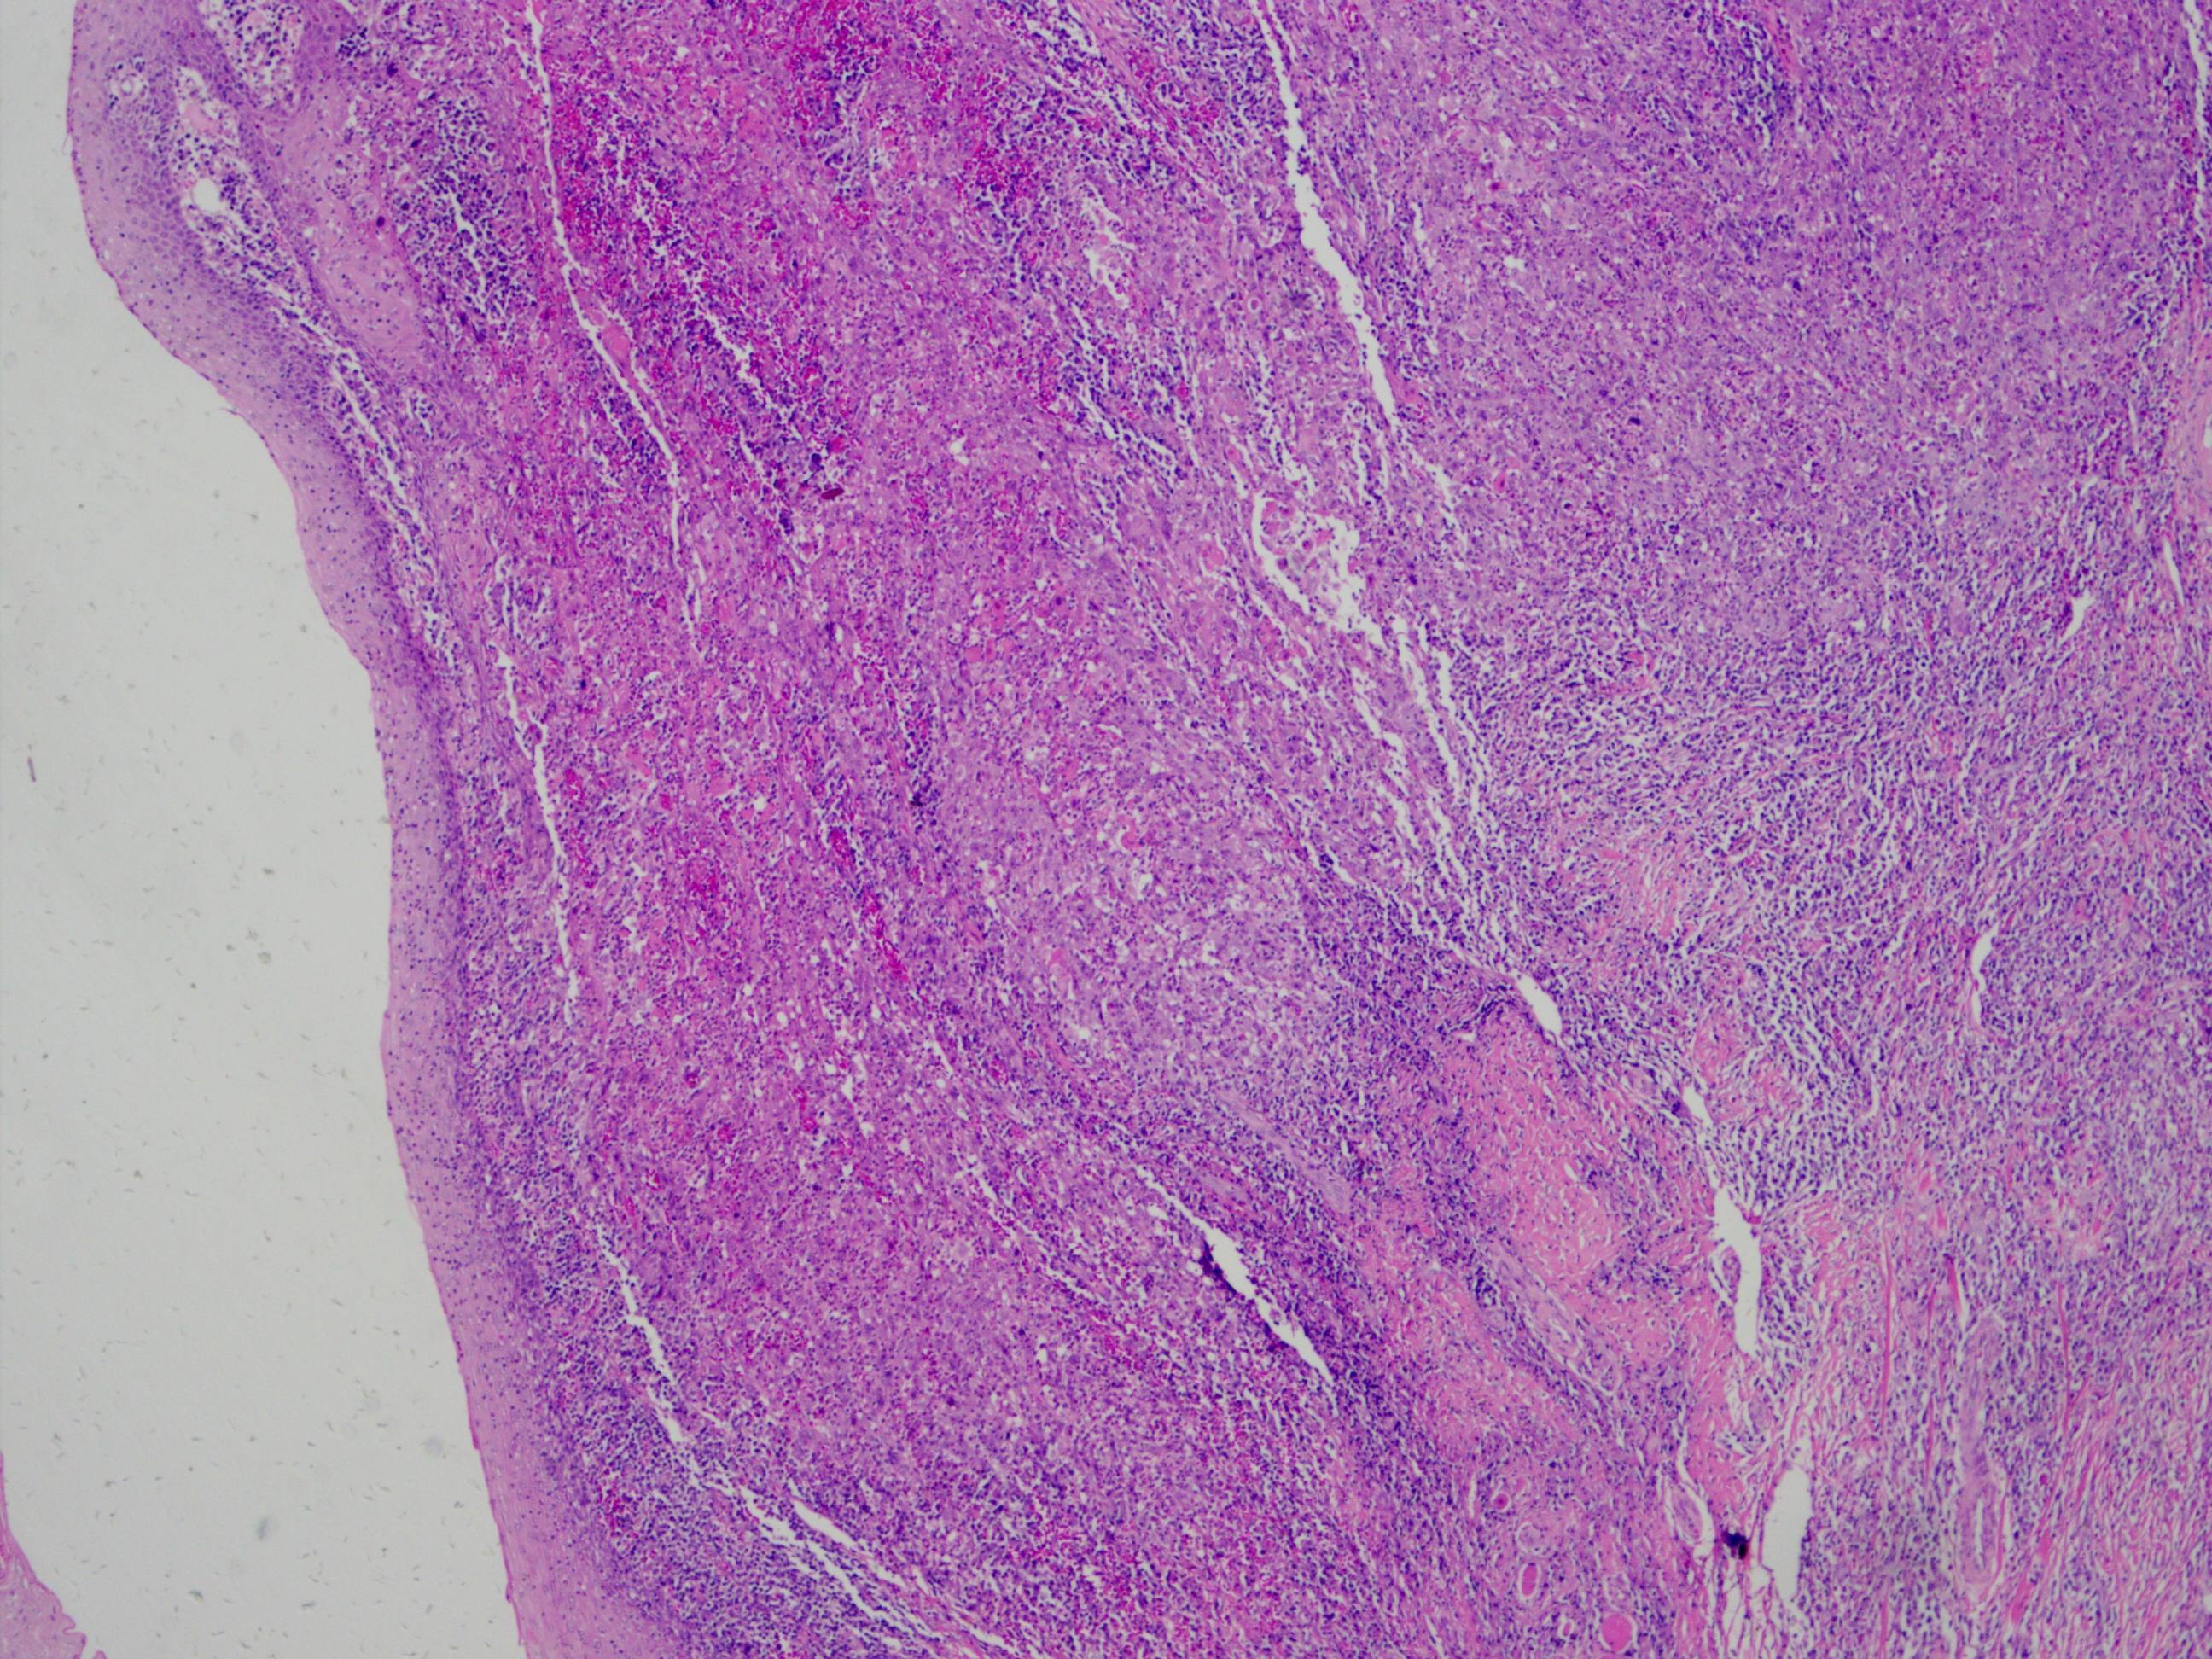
View 1: total magnification 40×.
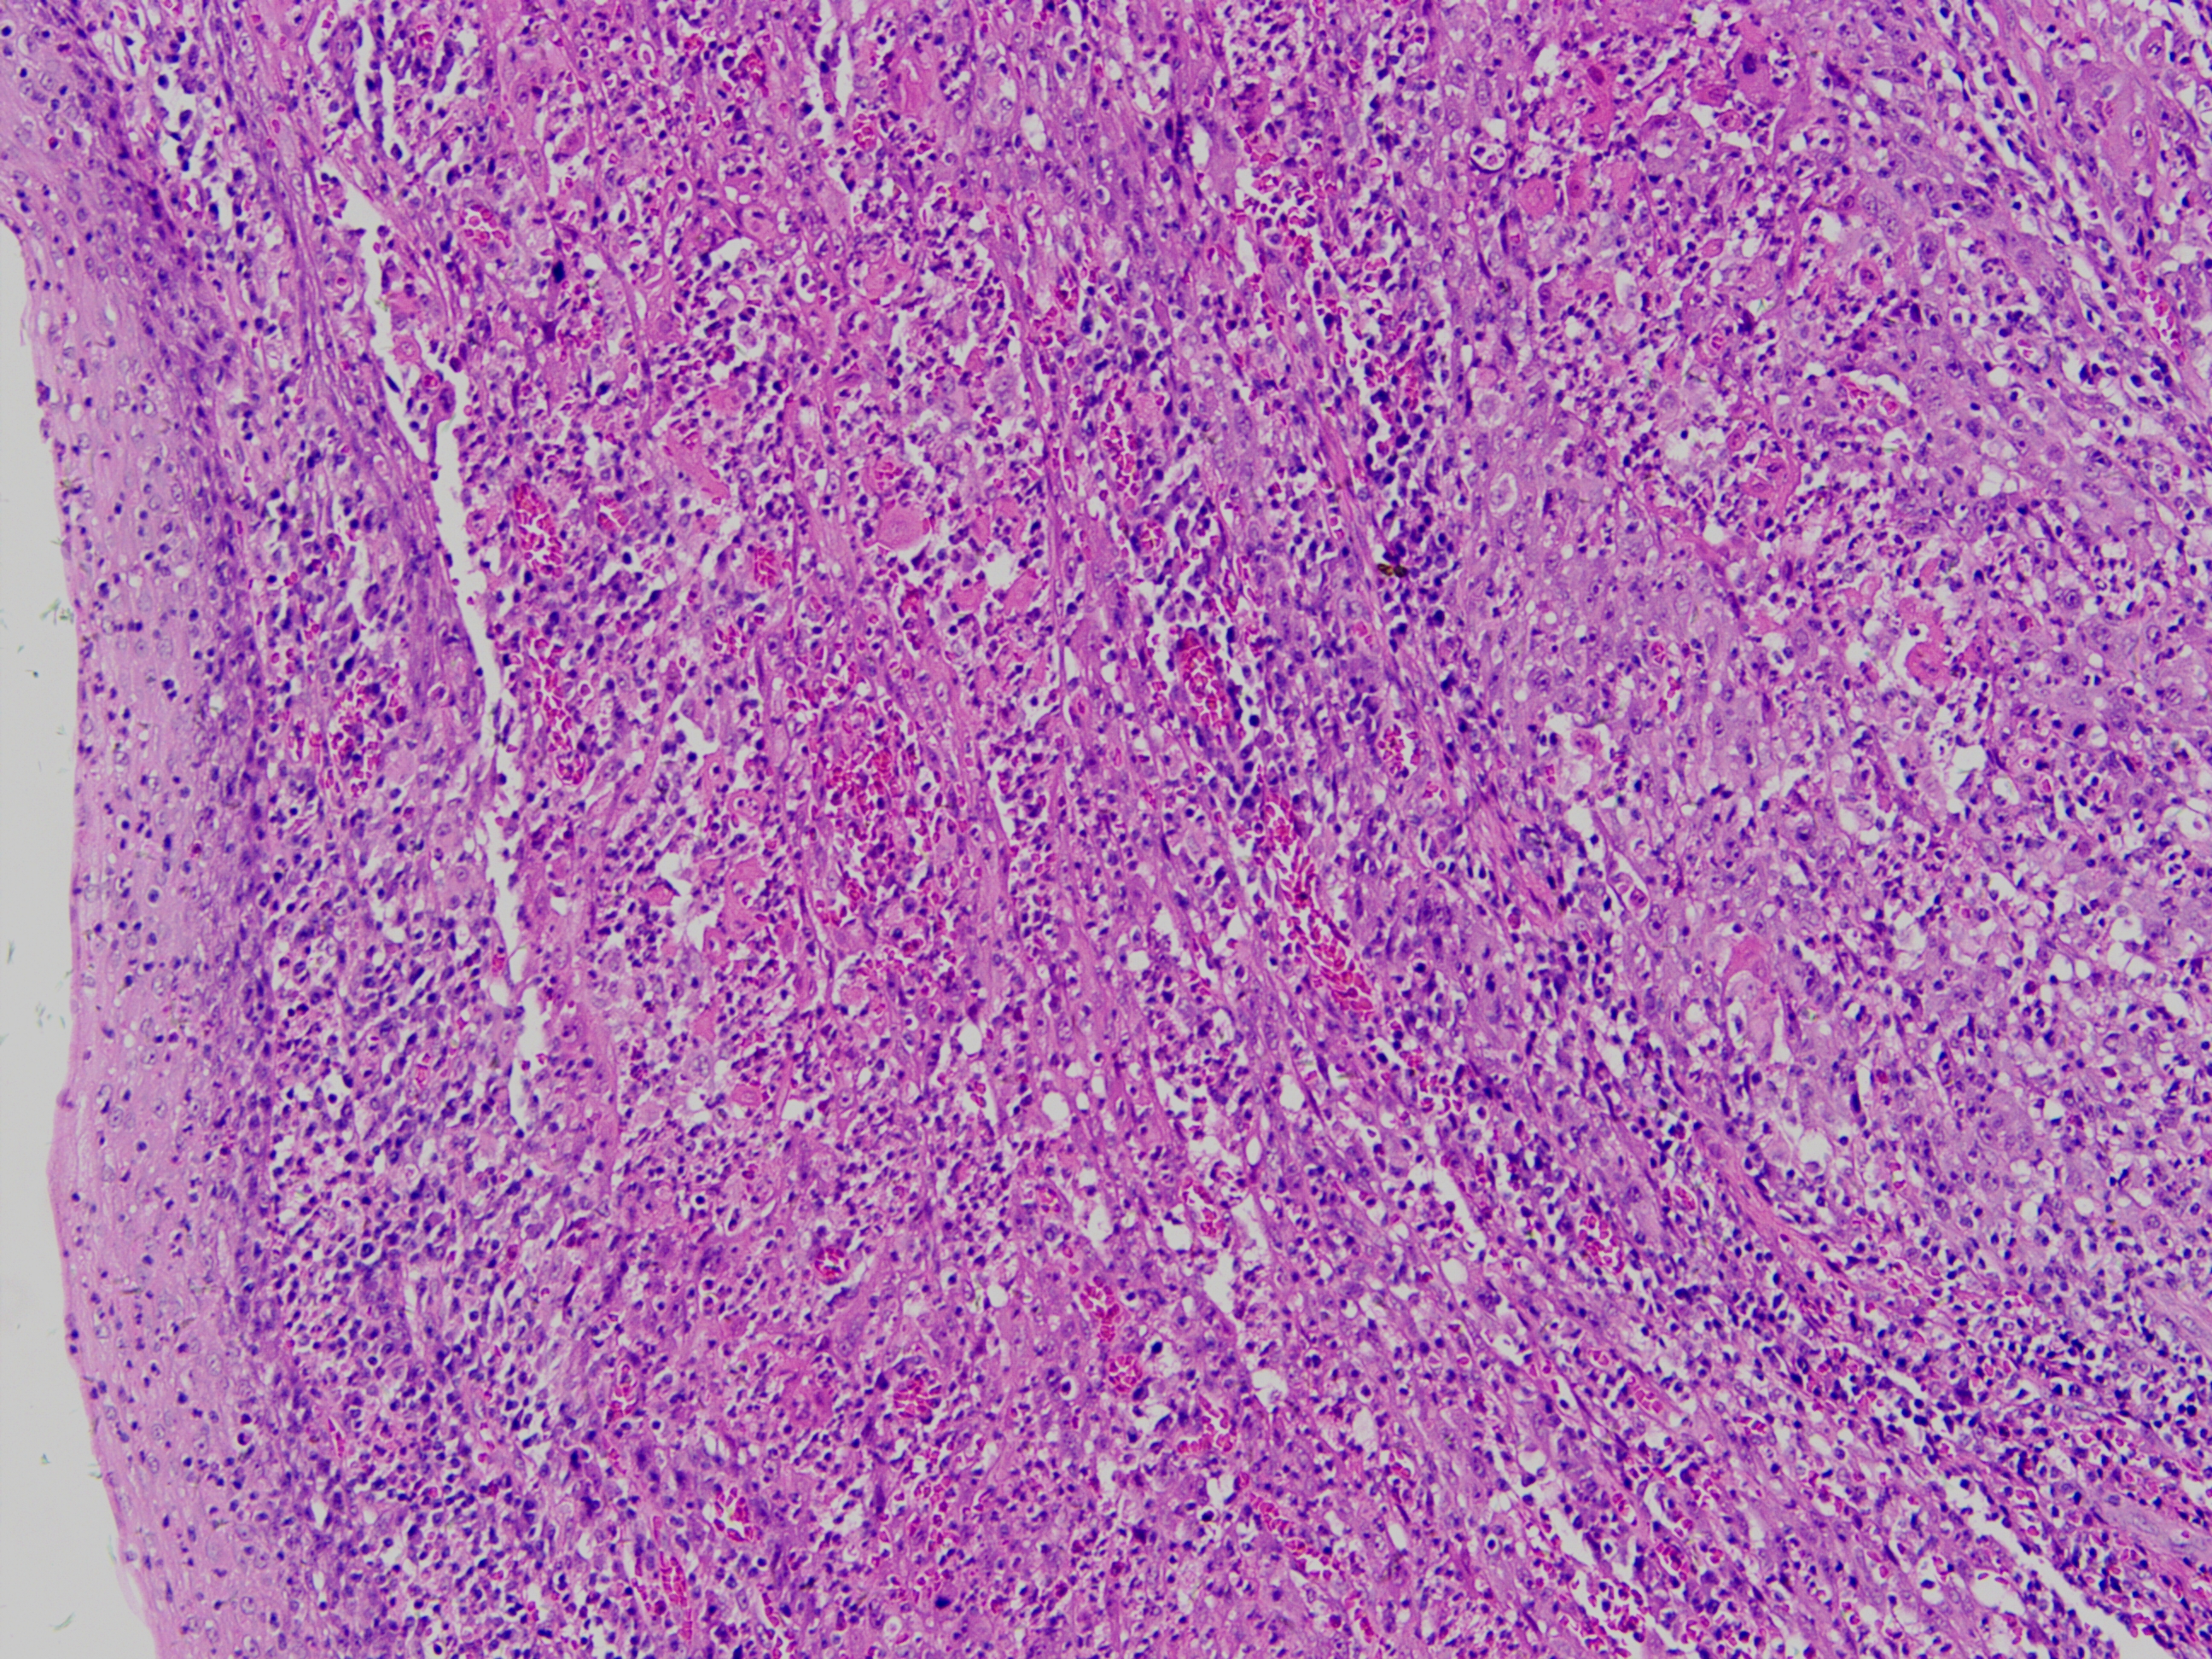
View 2: total magnification 100×.
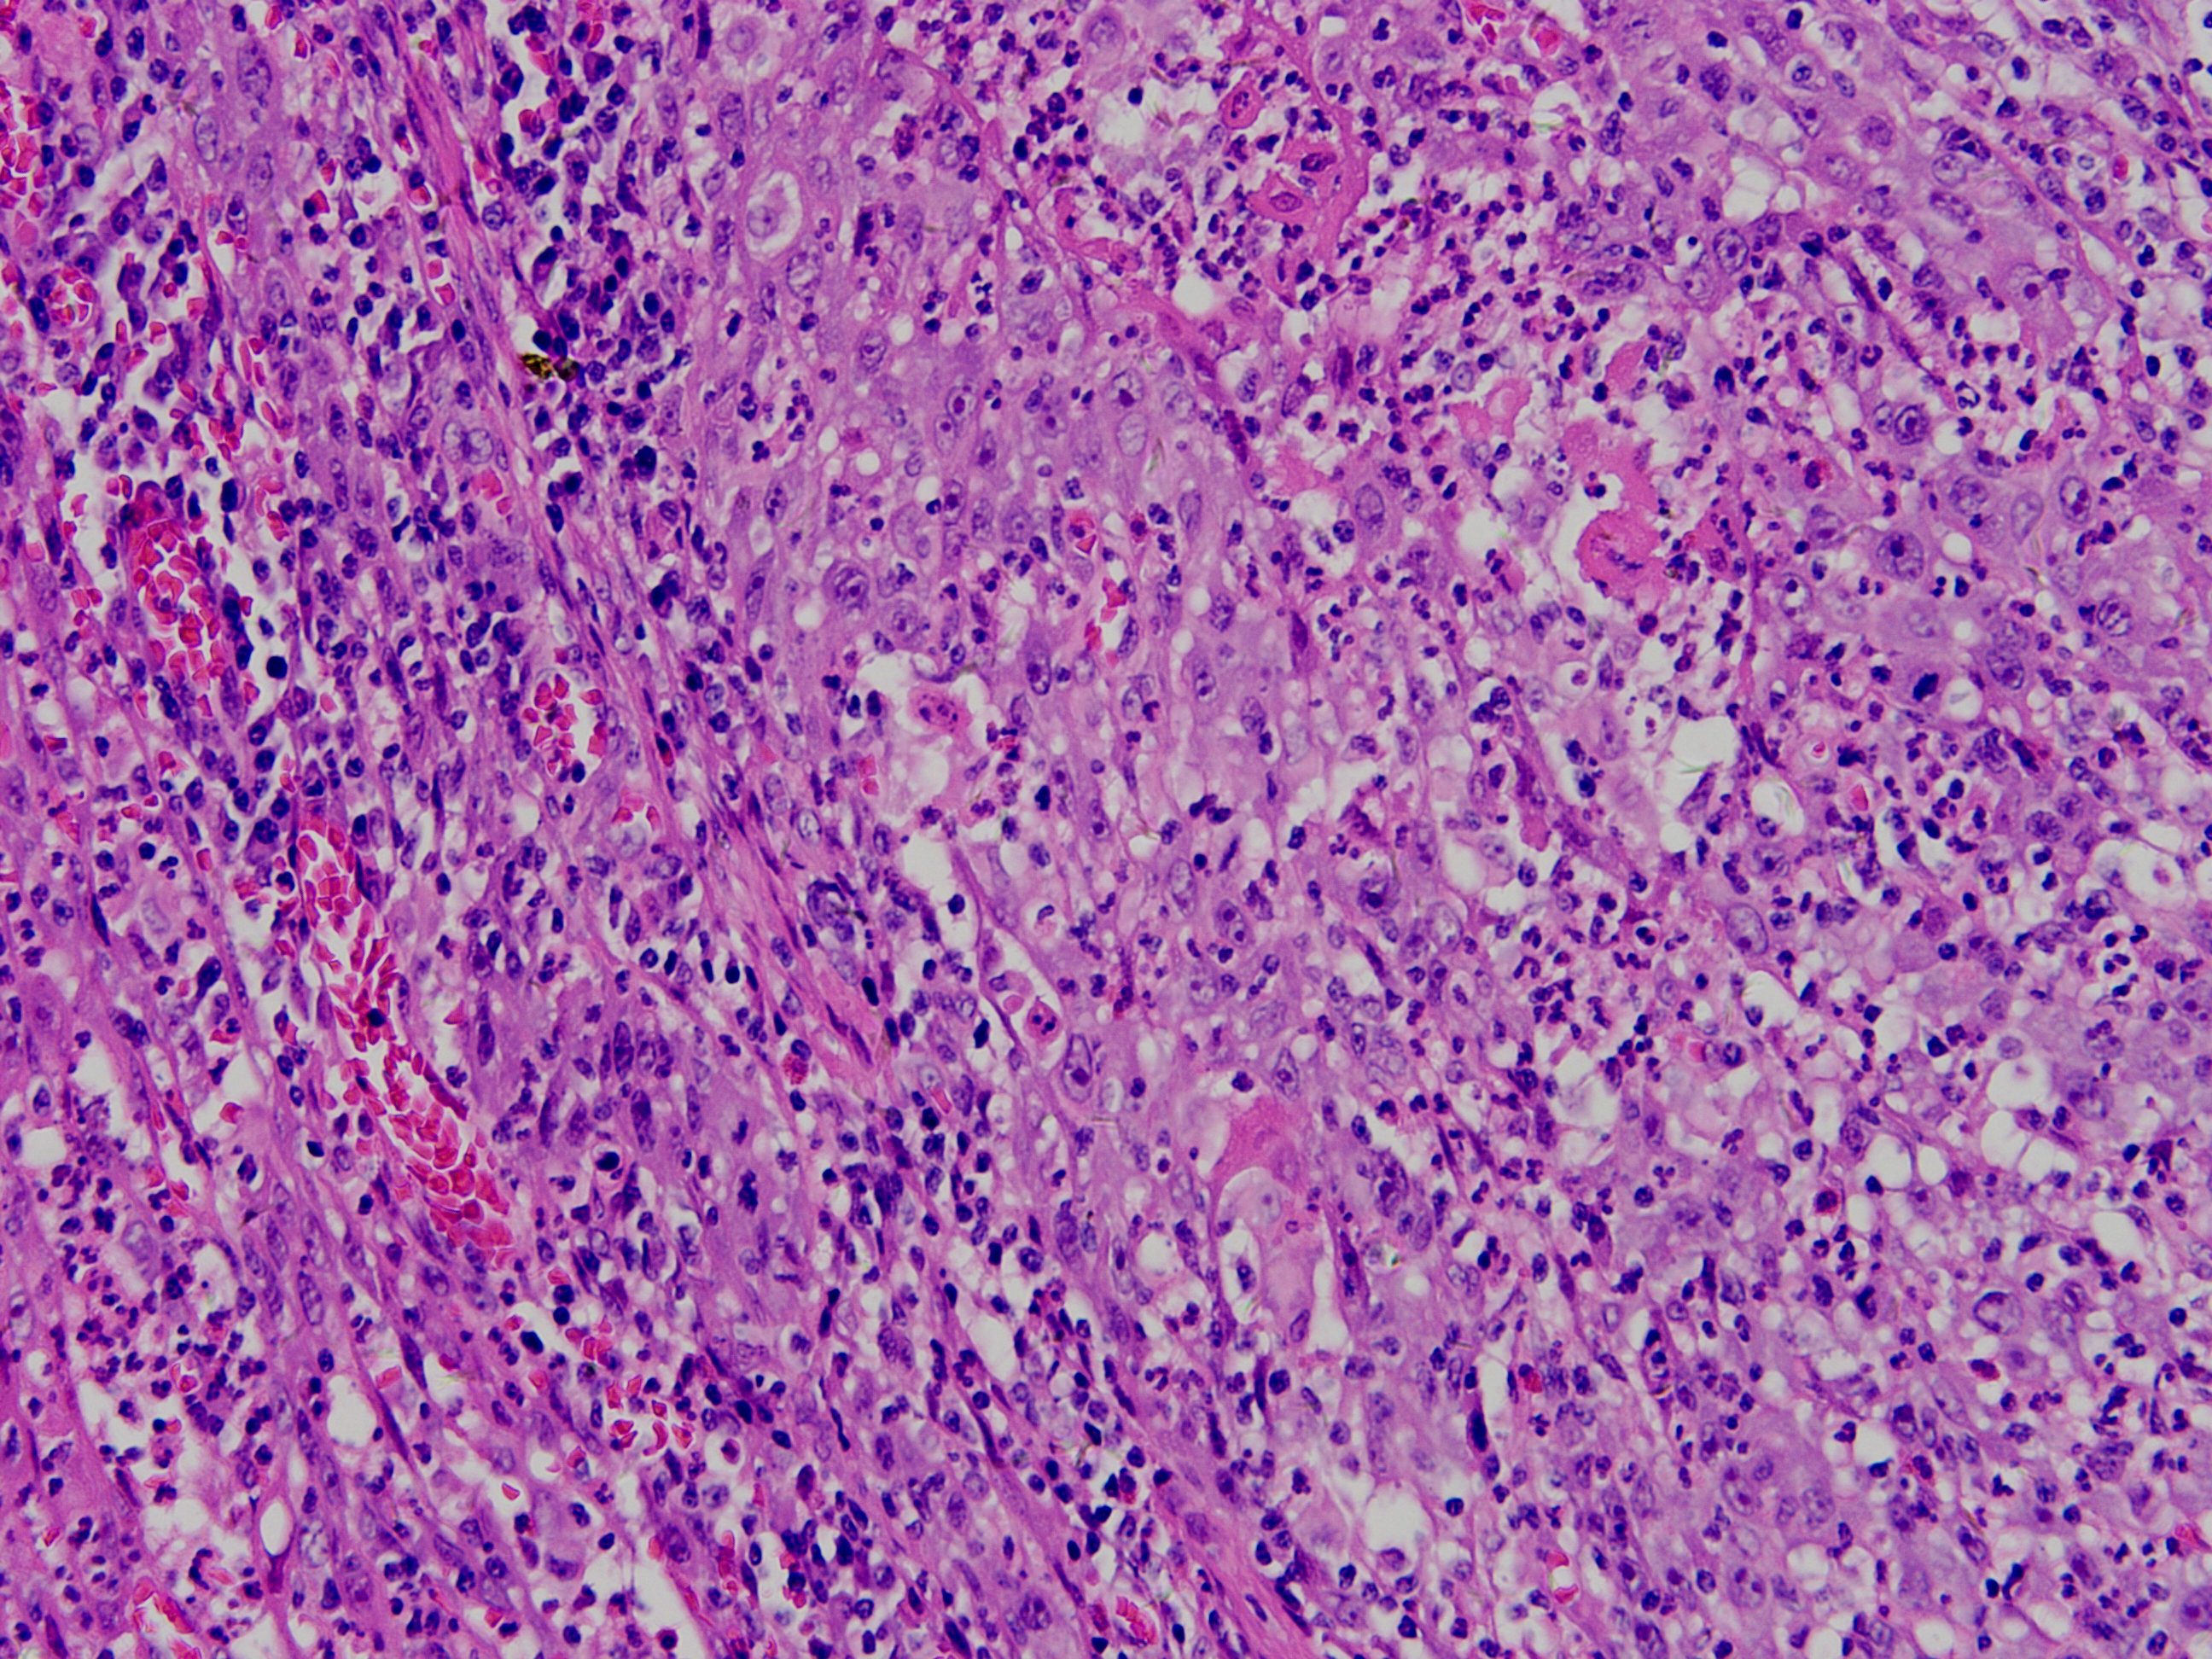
View 3: total magnification 200×.
Three views of one area: a lesion removed from the gingiva or jaw, stained with H&E, showing the tumor.
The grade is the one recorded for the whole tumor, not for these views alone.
The recorded diagnosis is squamous cell carcinoma (SCC), poorly differentiated.